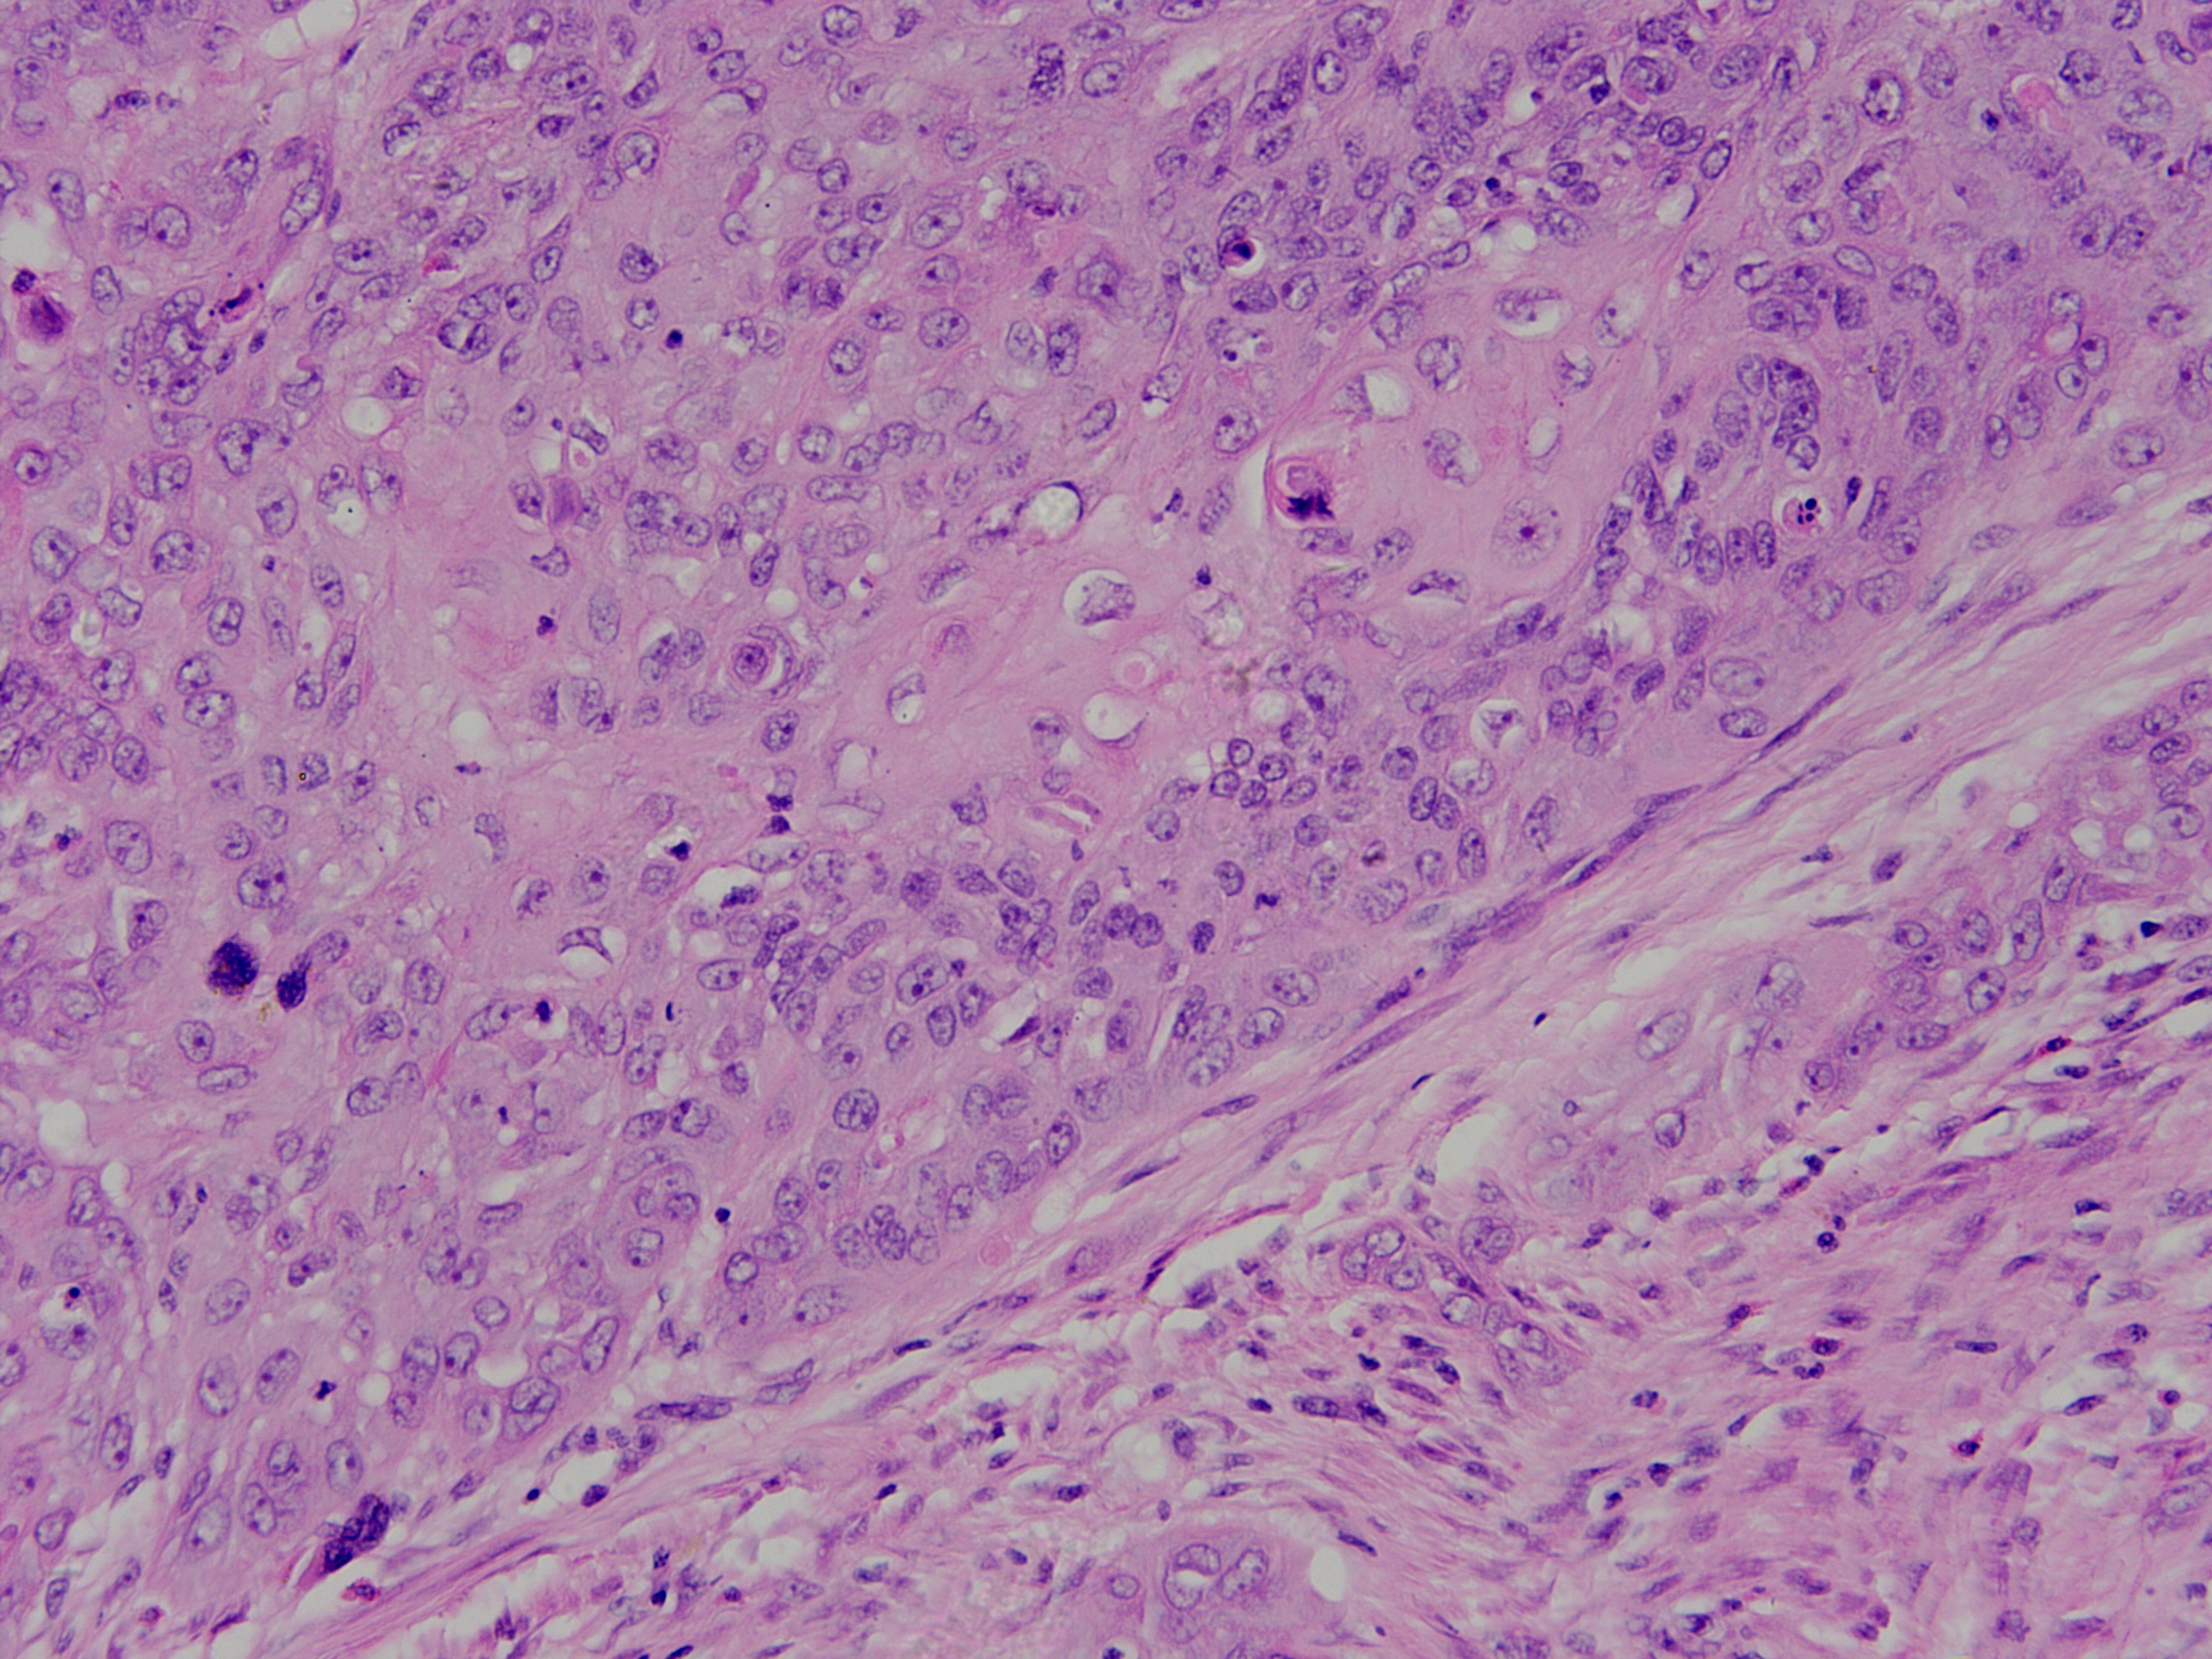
Above: original magnification ×200.
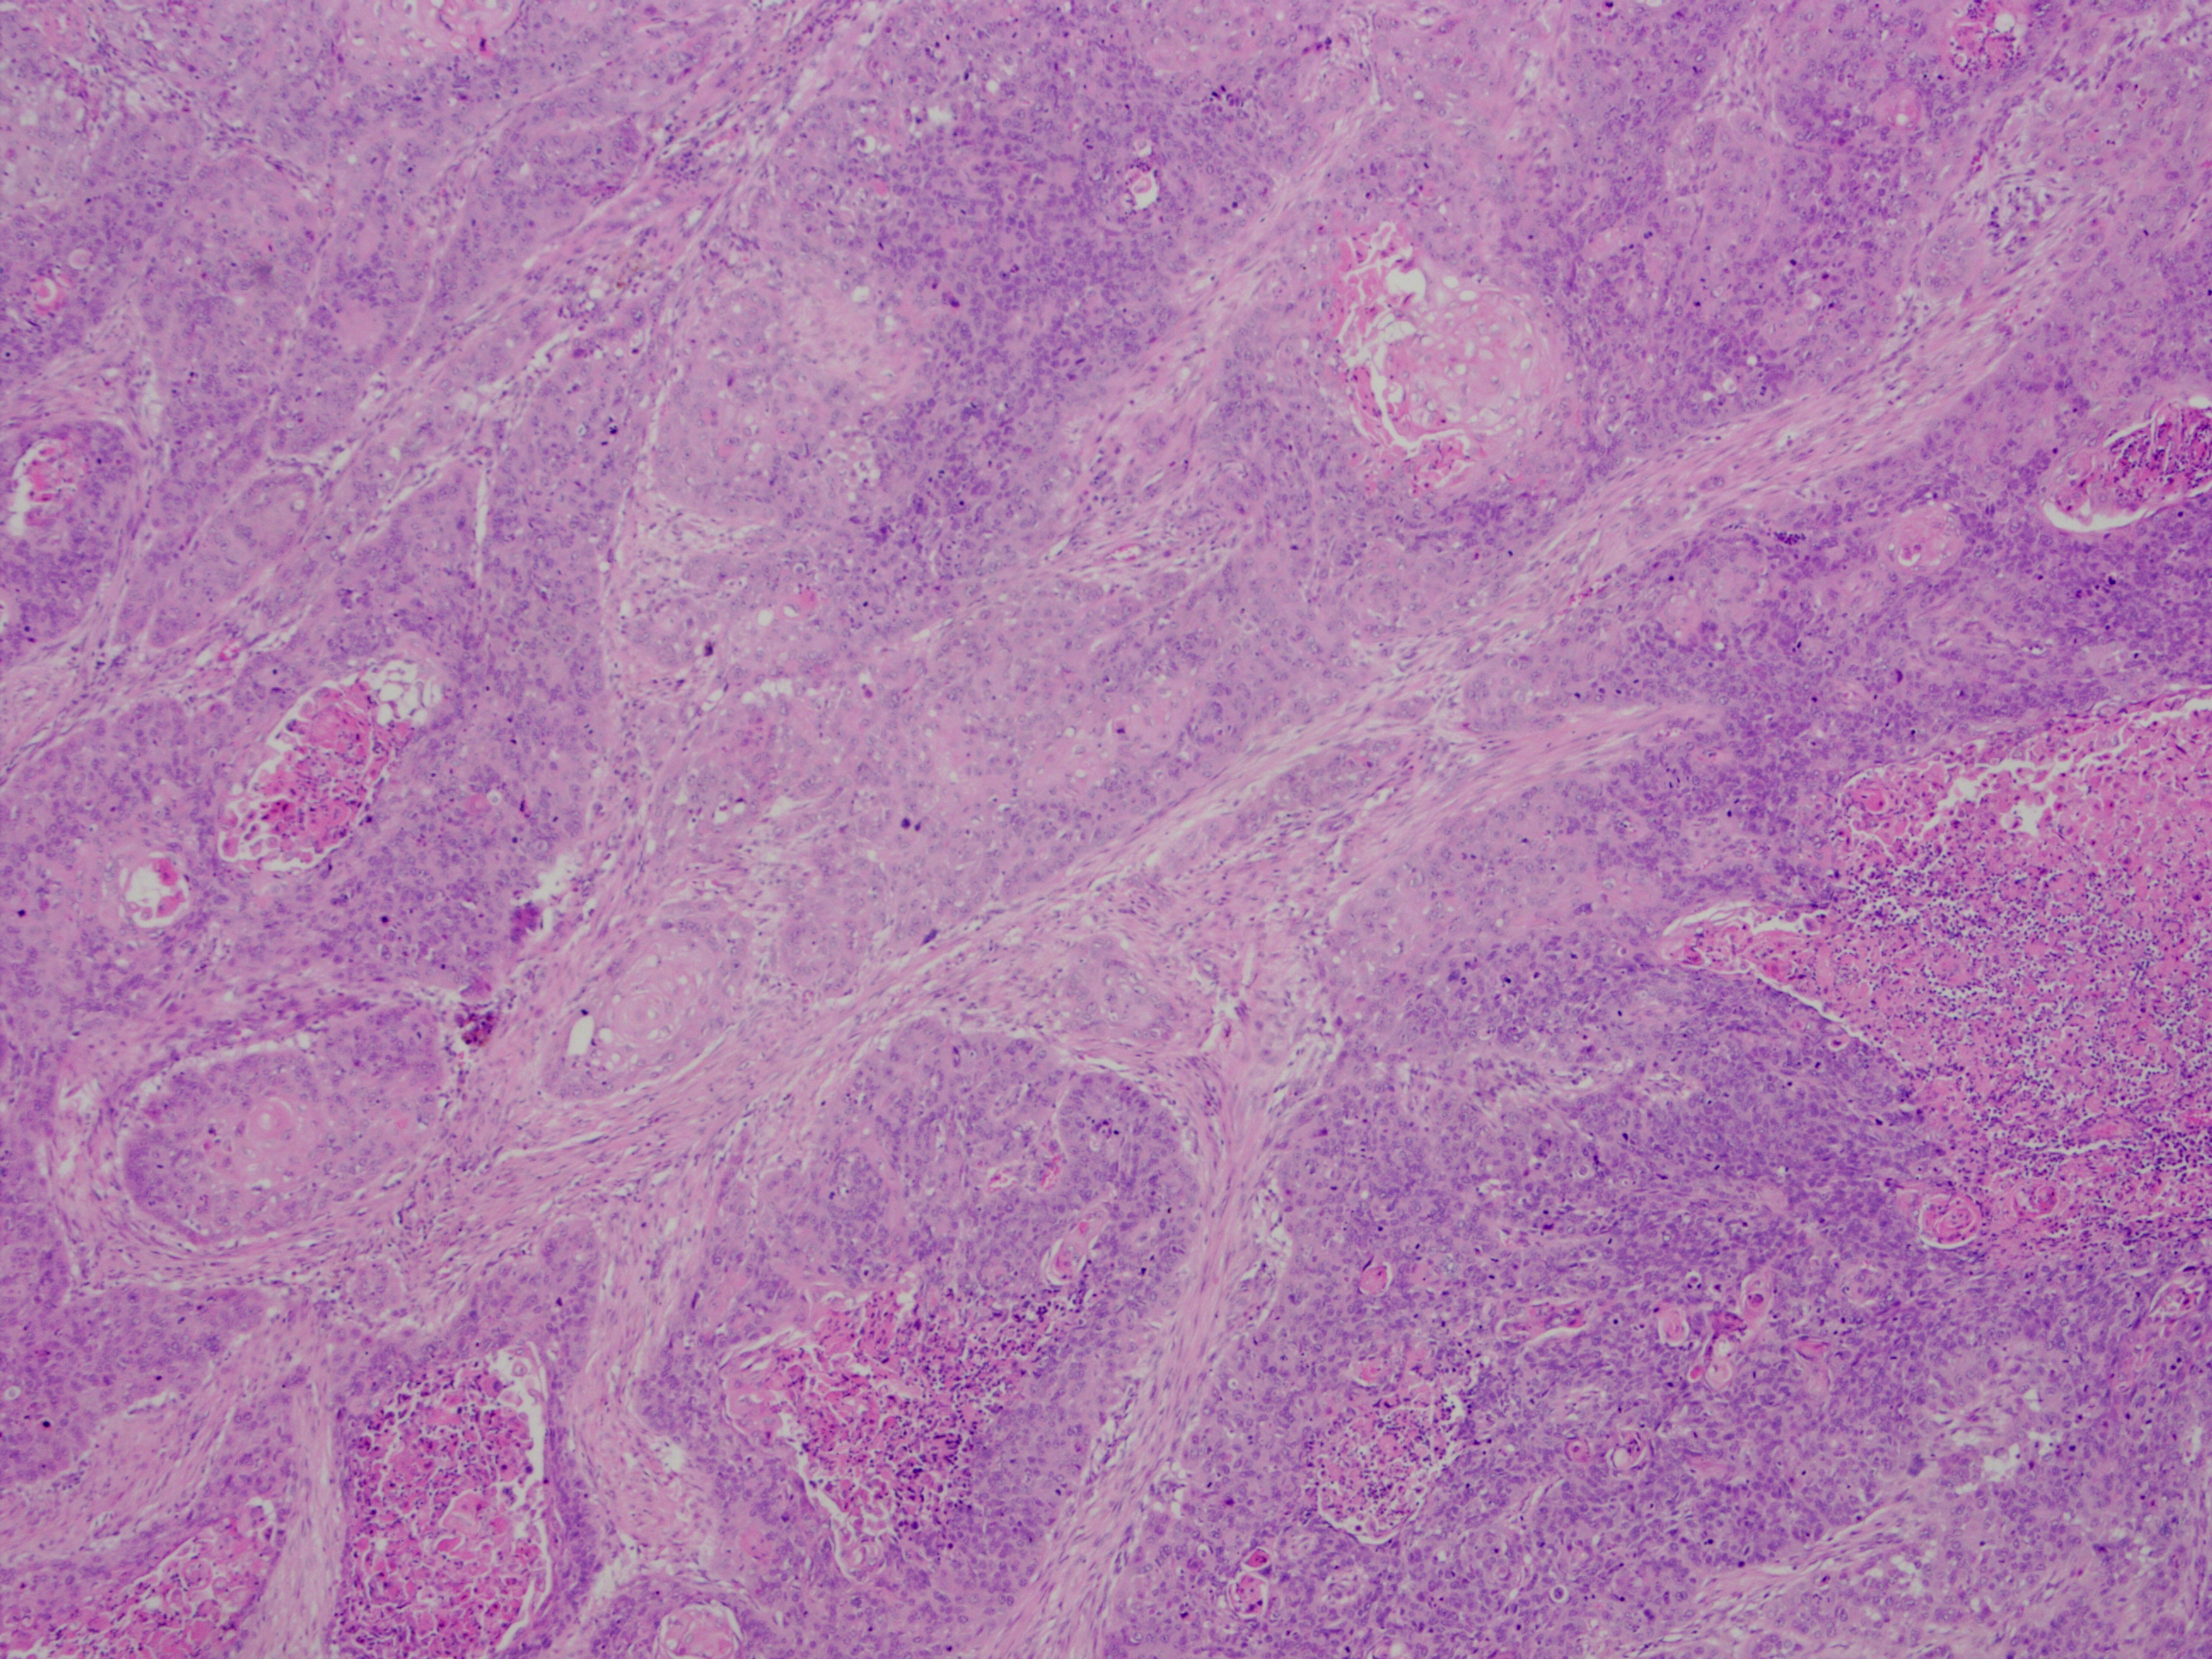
Above: original magnification ×40.
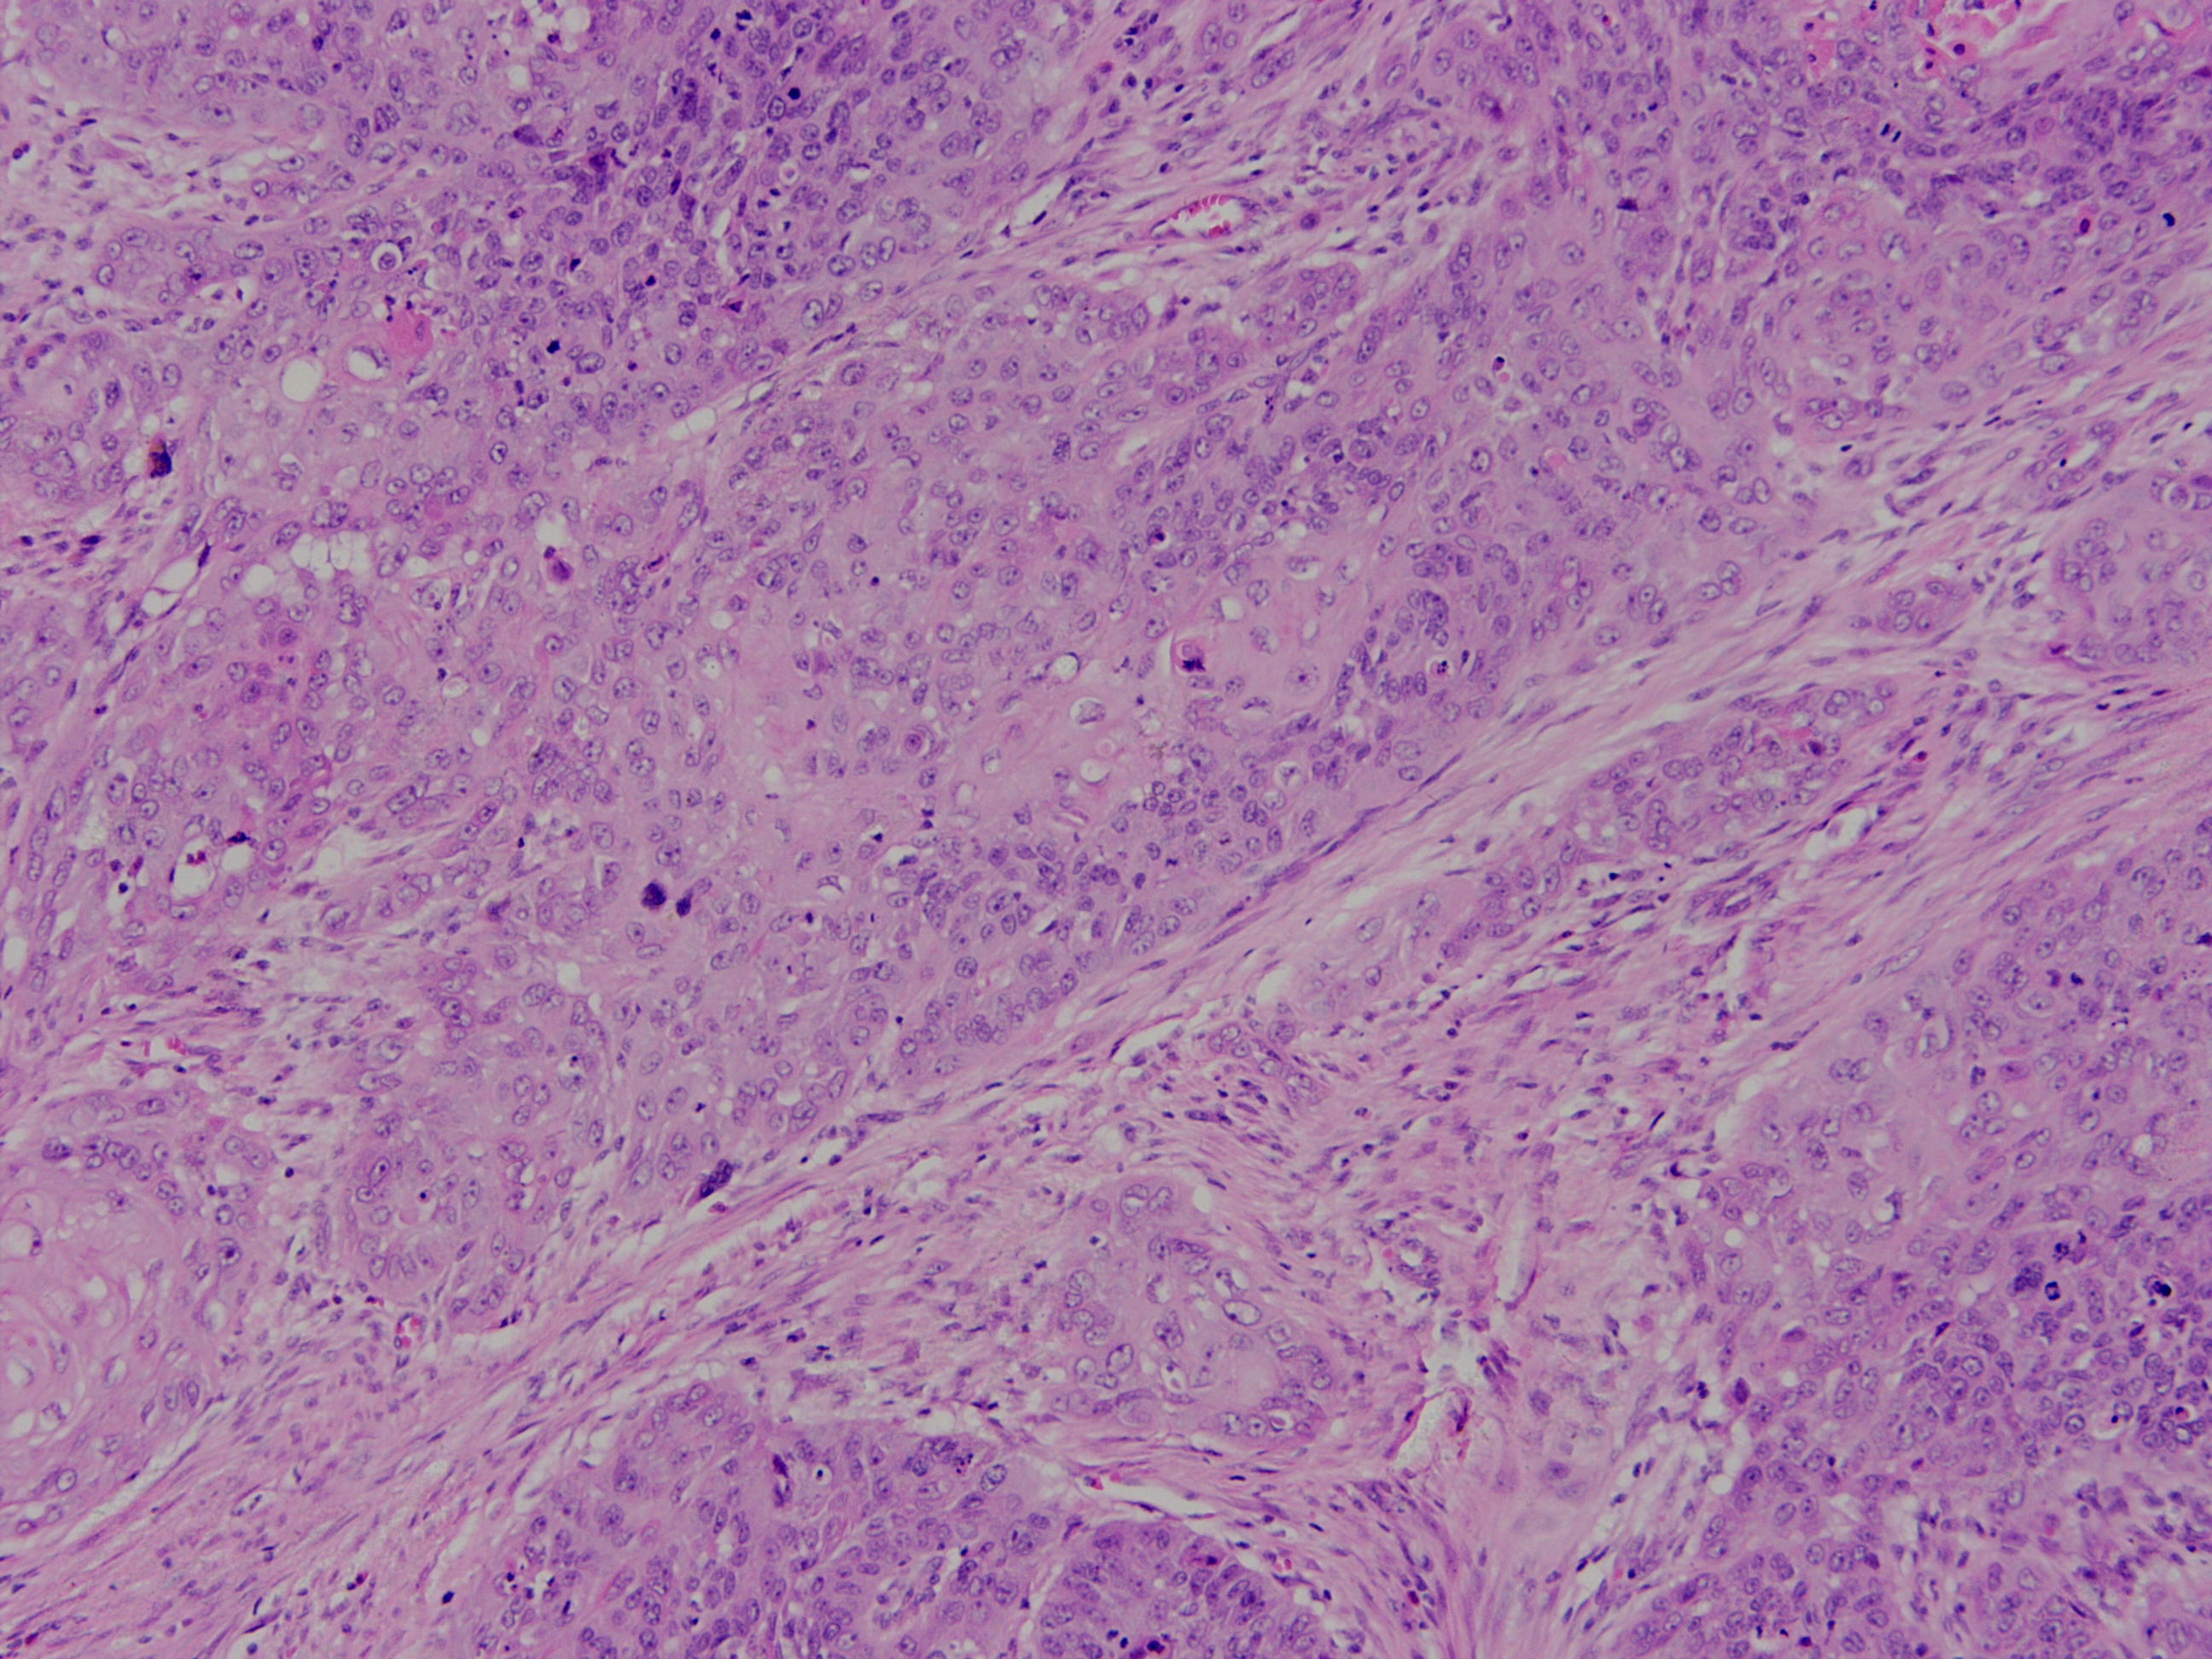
Above: original magnification ×100.
Light microscopy, hematoxylin and eosin stain, tissue from the tongue. In view is the center of the lesion.
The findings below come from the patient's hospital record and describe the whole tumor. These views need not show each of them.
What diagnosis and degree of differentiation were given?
Squamous cell carcinoma, moderately differentiated.
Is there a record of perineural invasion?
No.
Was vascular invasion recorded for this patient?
No, none was recorded.
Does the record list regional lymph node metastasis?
No, none was recorded.
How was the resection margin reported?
Negative.